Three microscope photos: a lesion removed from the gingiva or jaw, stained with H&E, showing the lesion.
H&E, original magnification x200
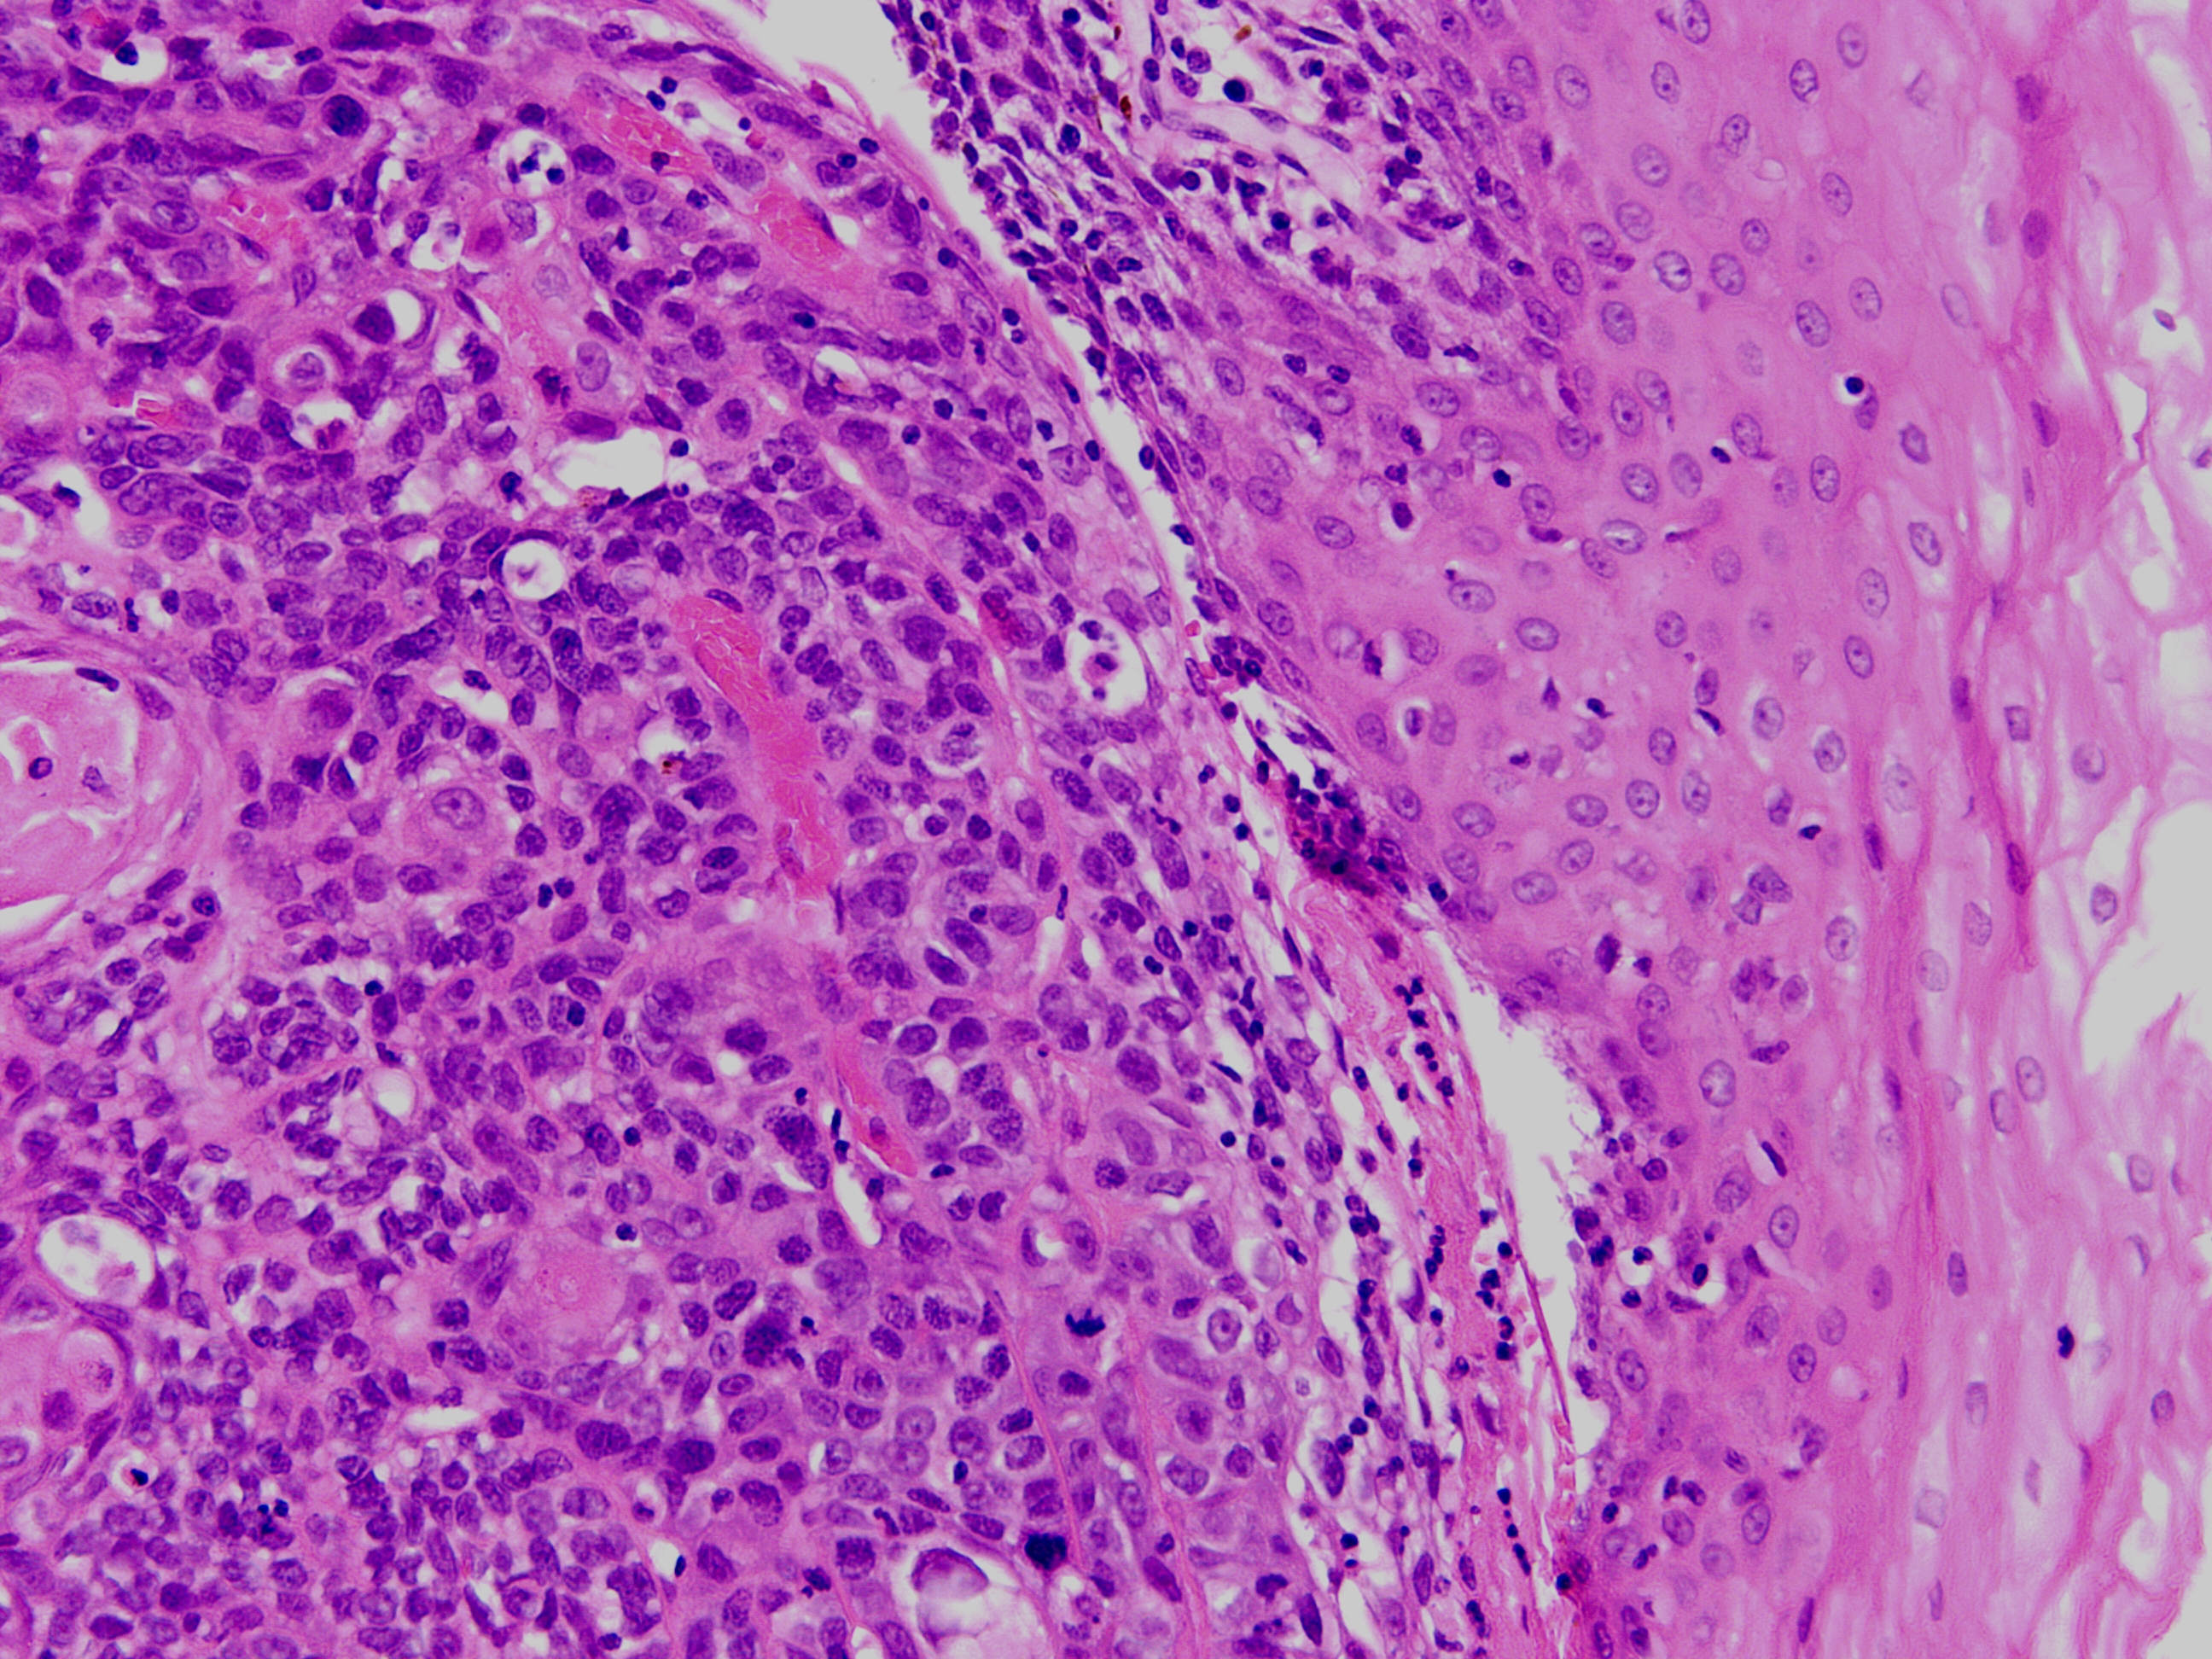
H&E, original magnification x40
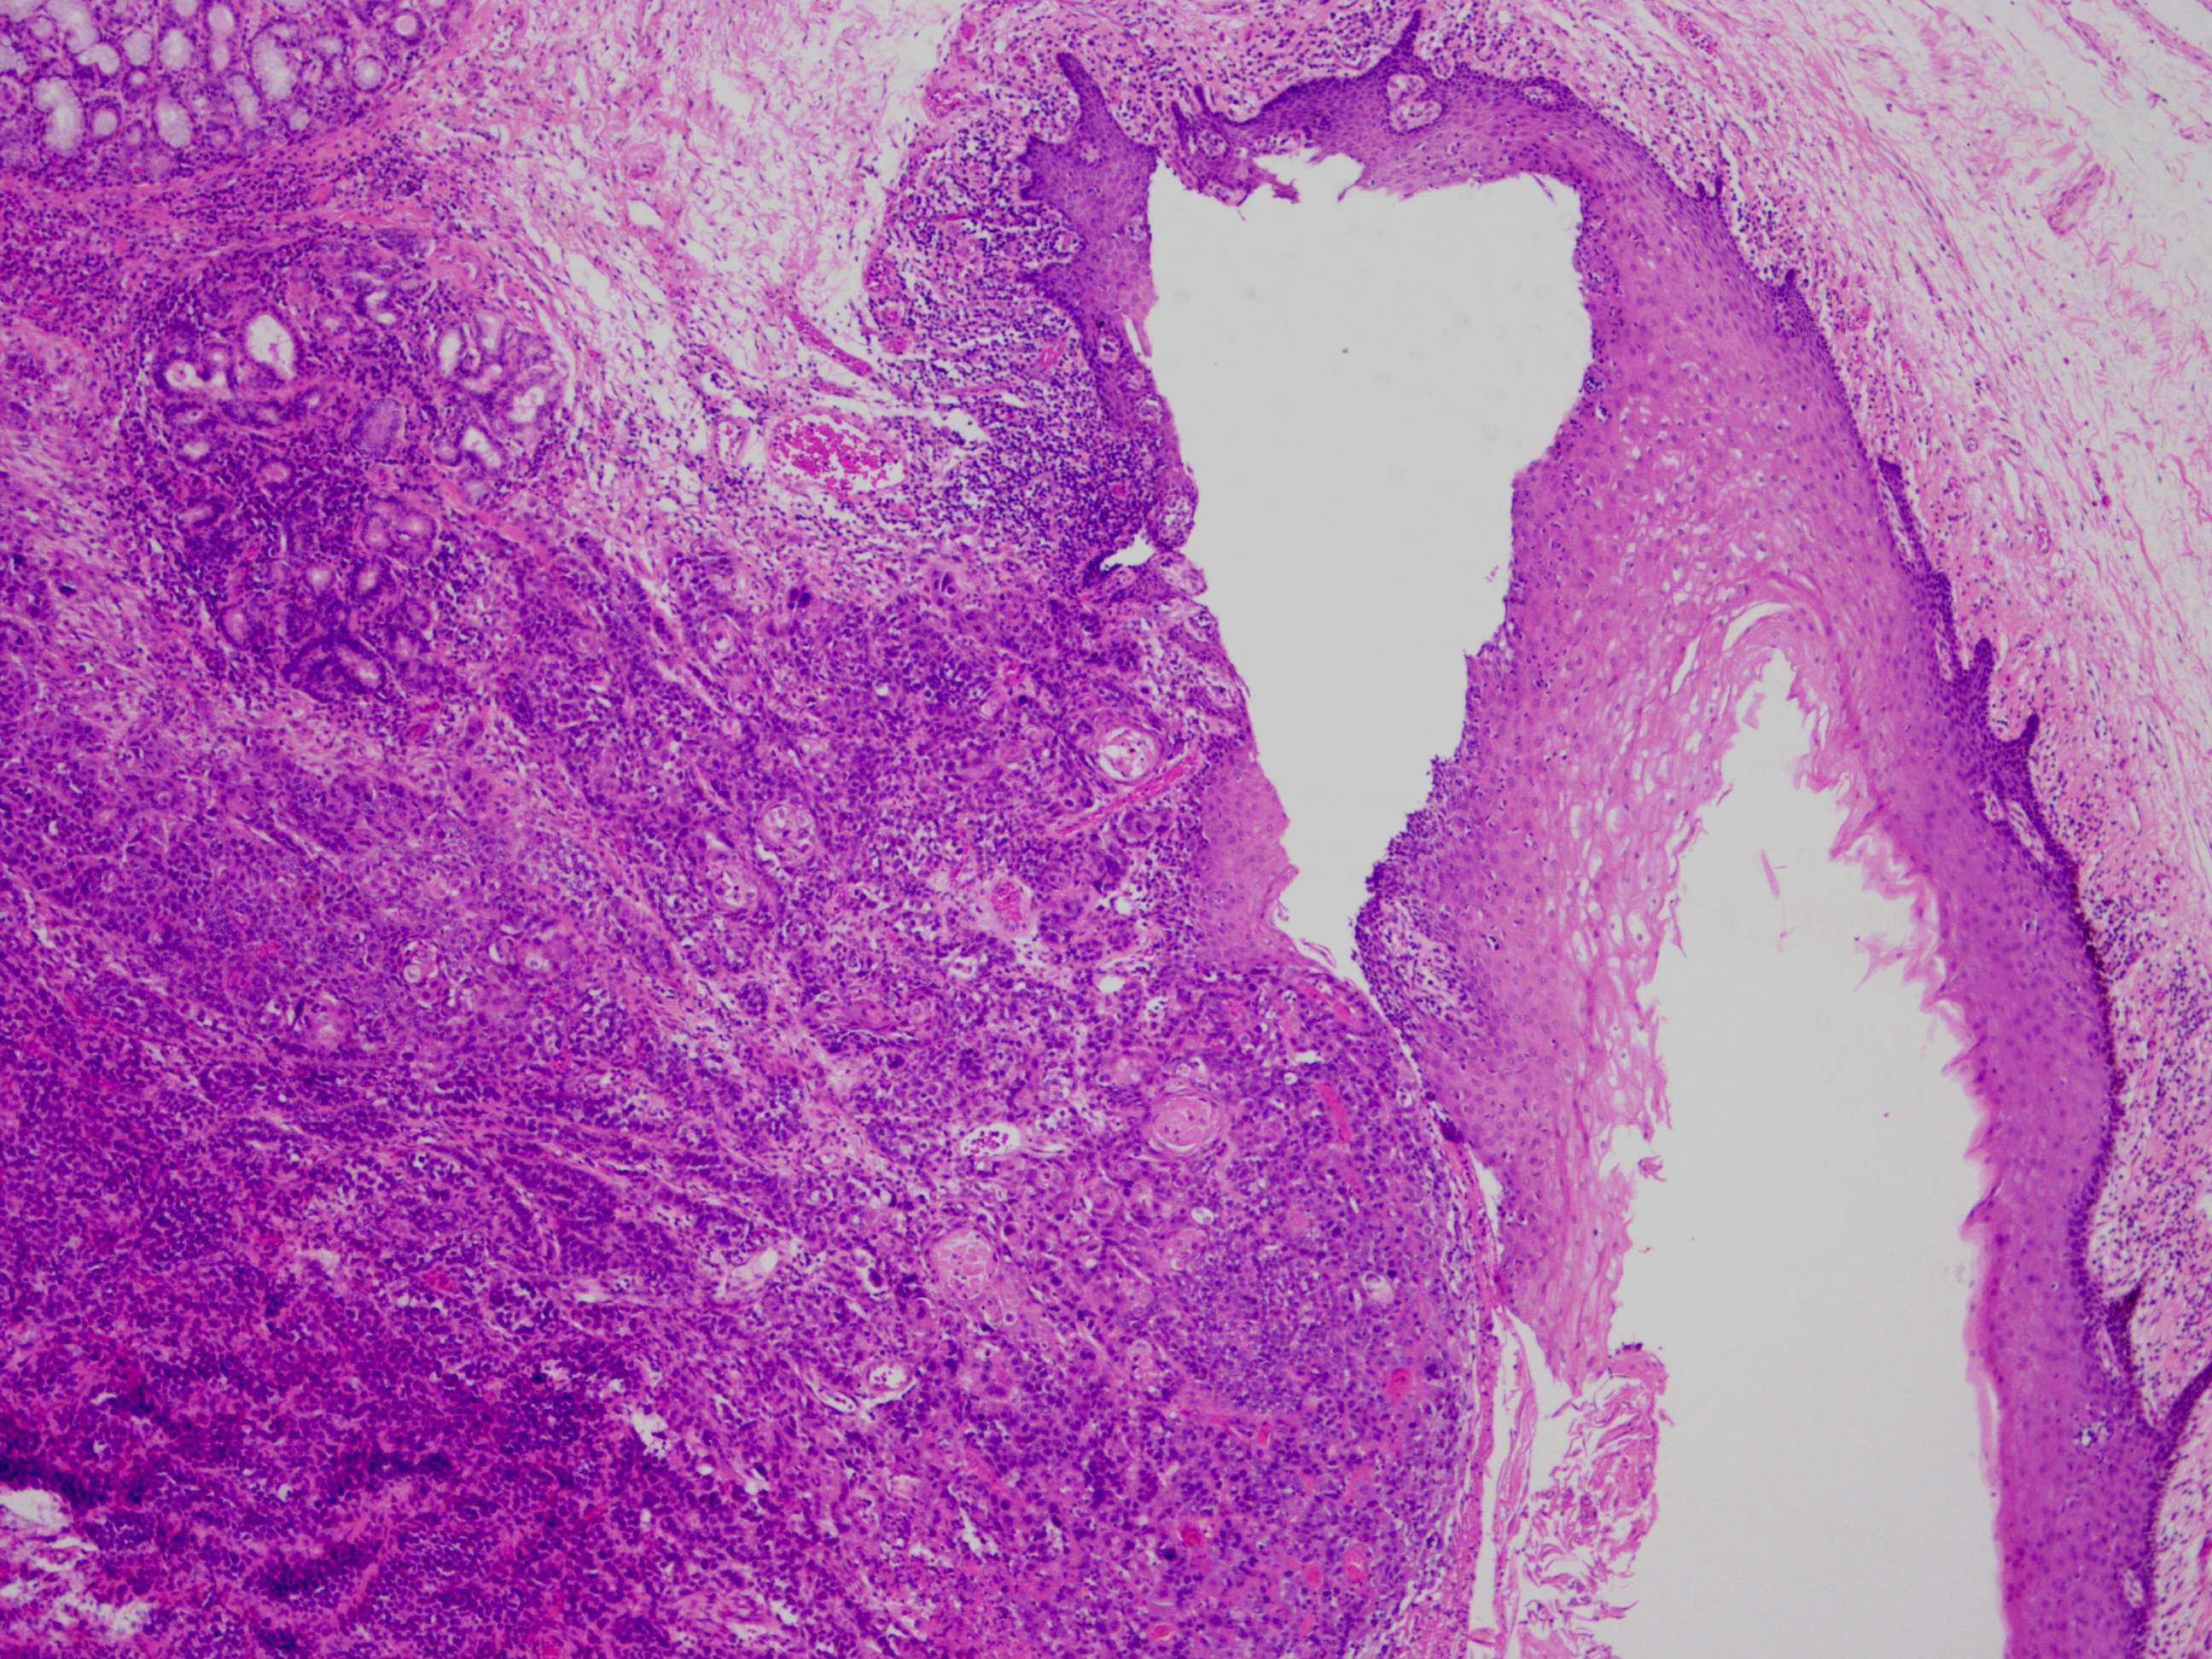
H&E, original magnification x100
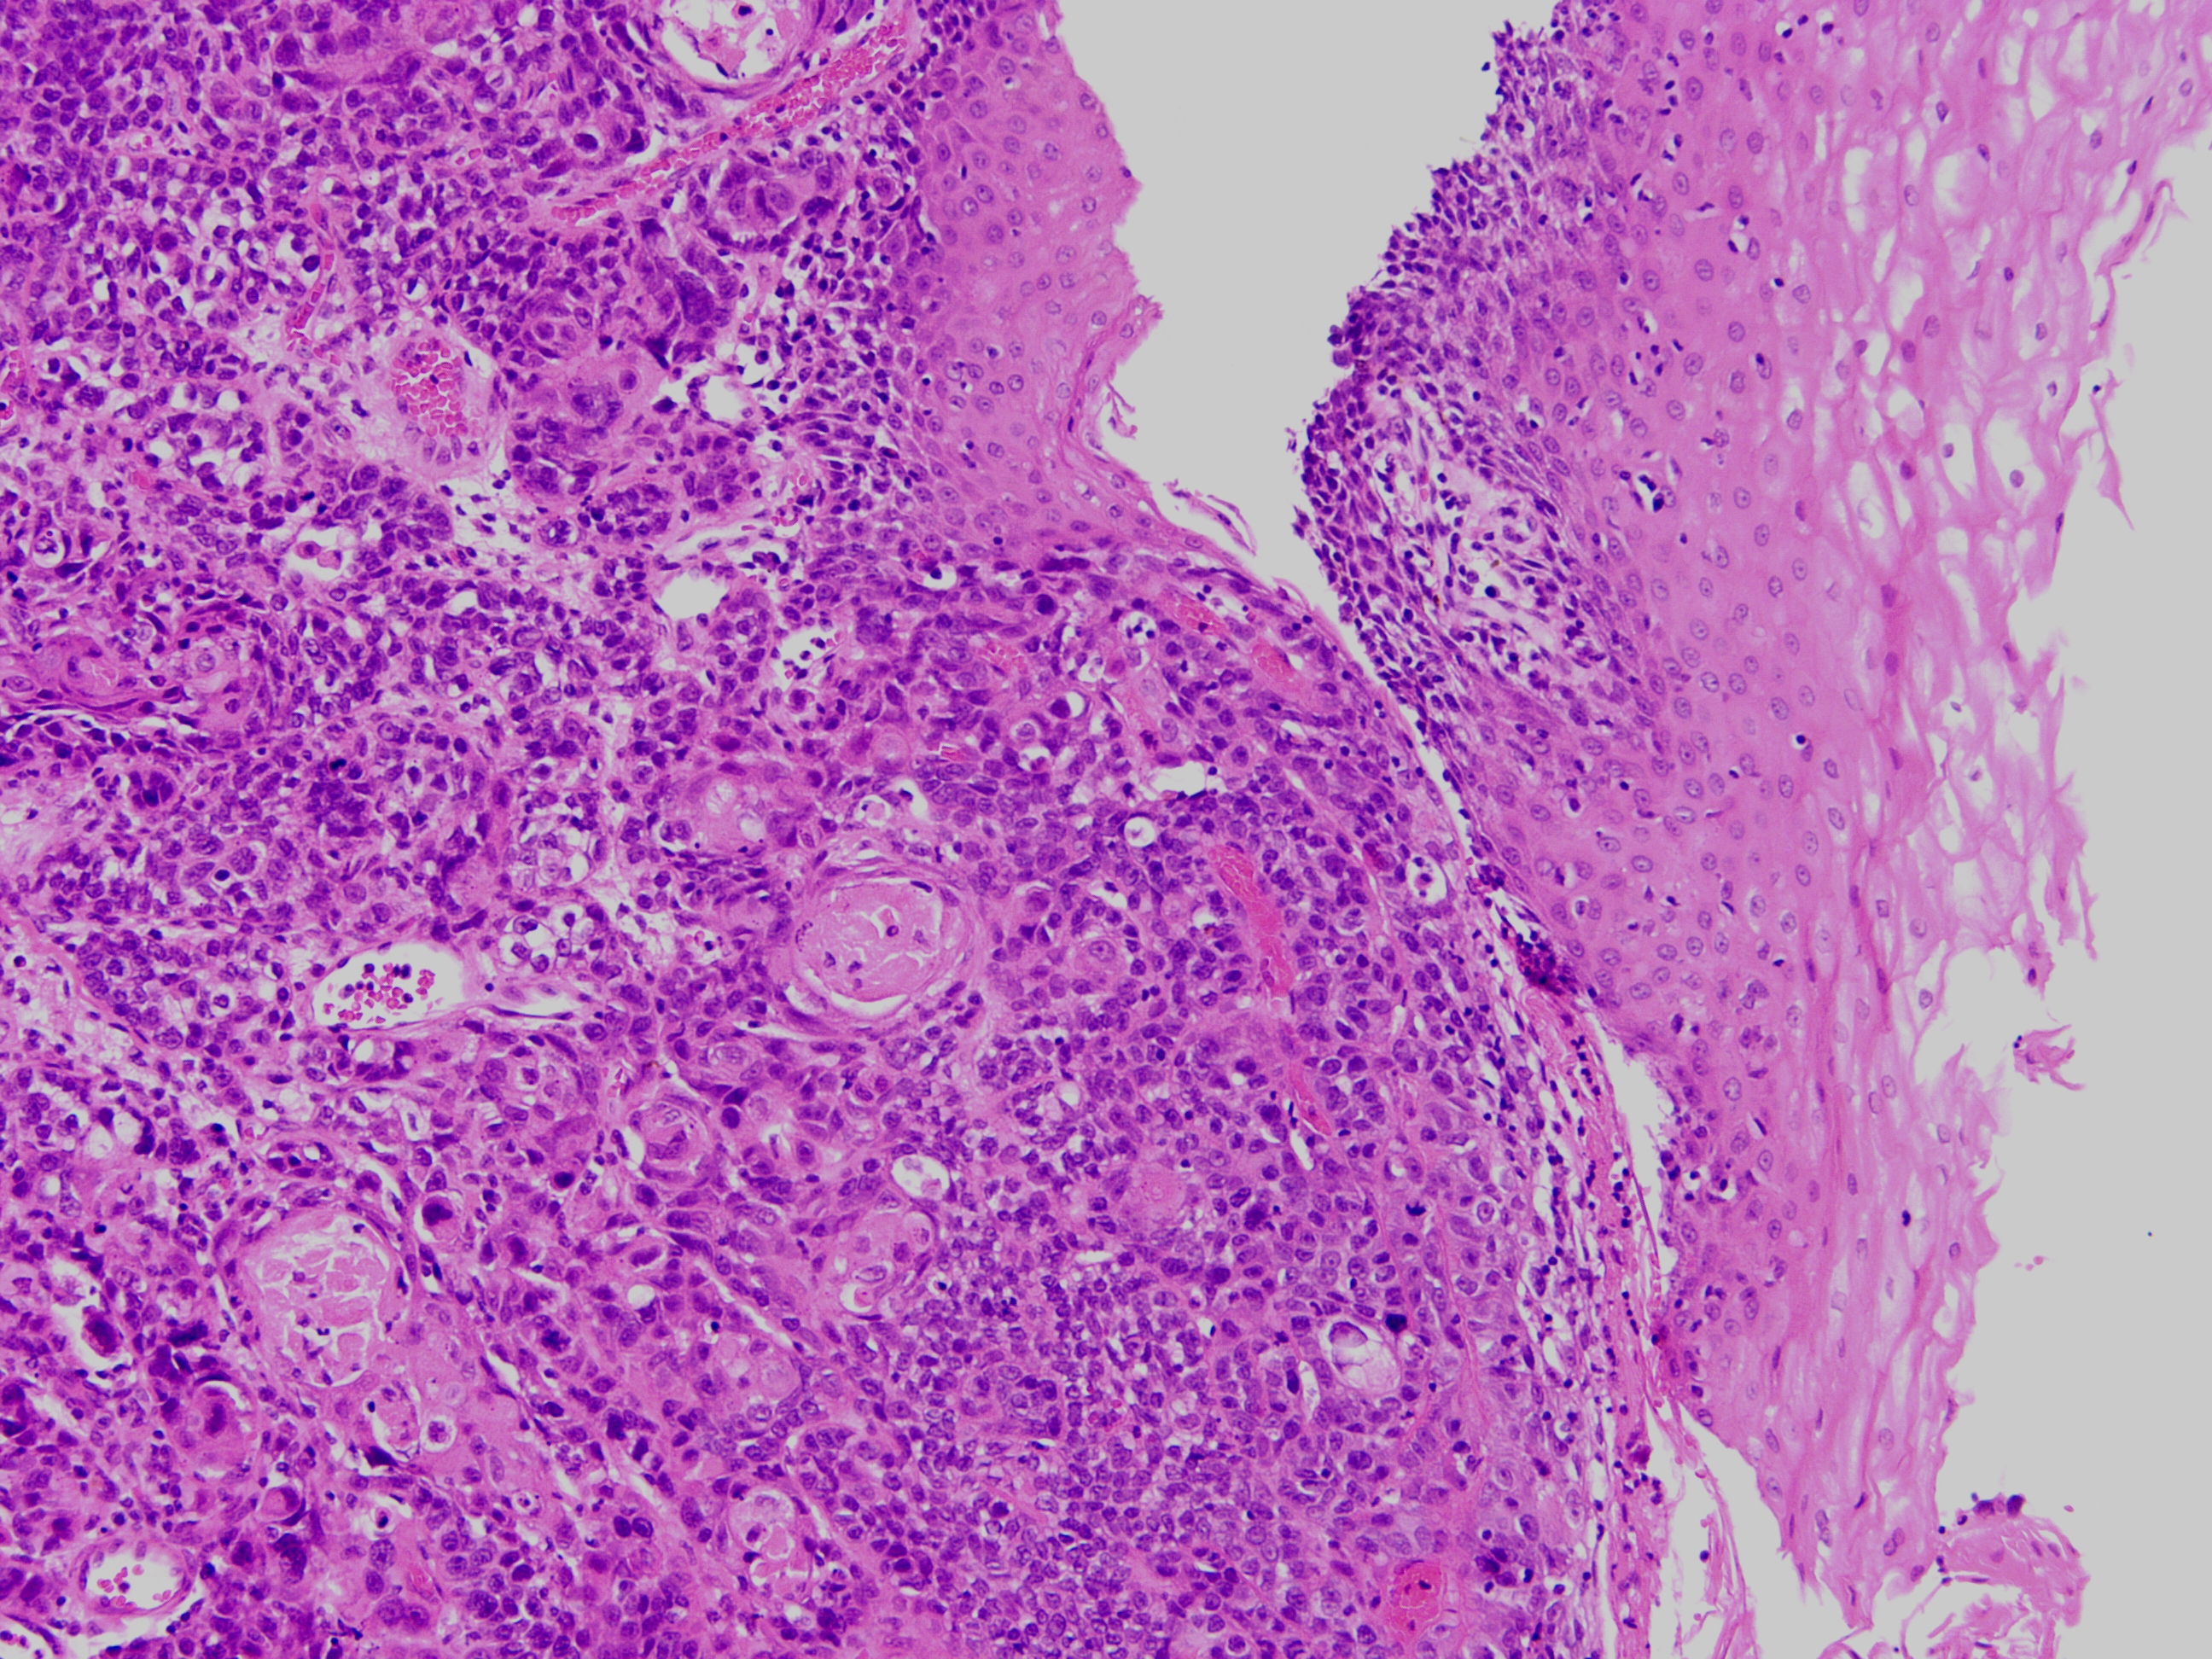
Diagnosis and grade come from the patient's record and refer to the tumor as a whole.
Pathology gave a diagnosis of squamous cell carcinoma, poorly differentiated.